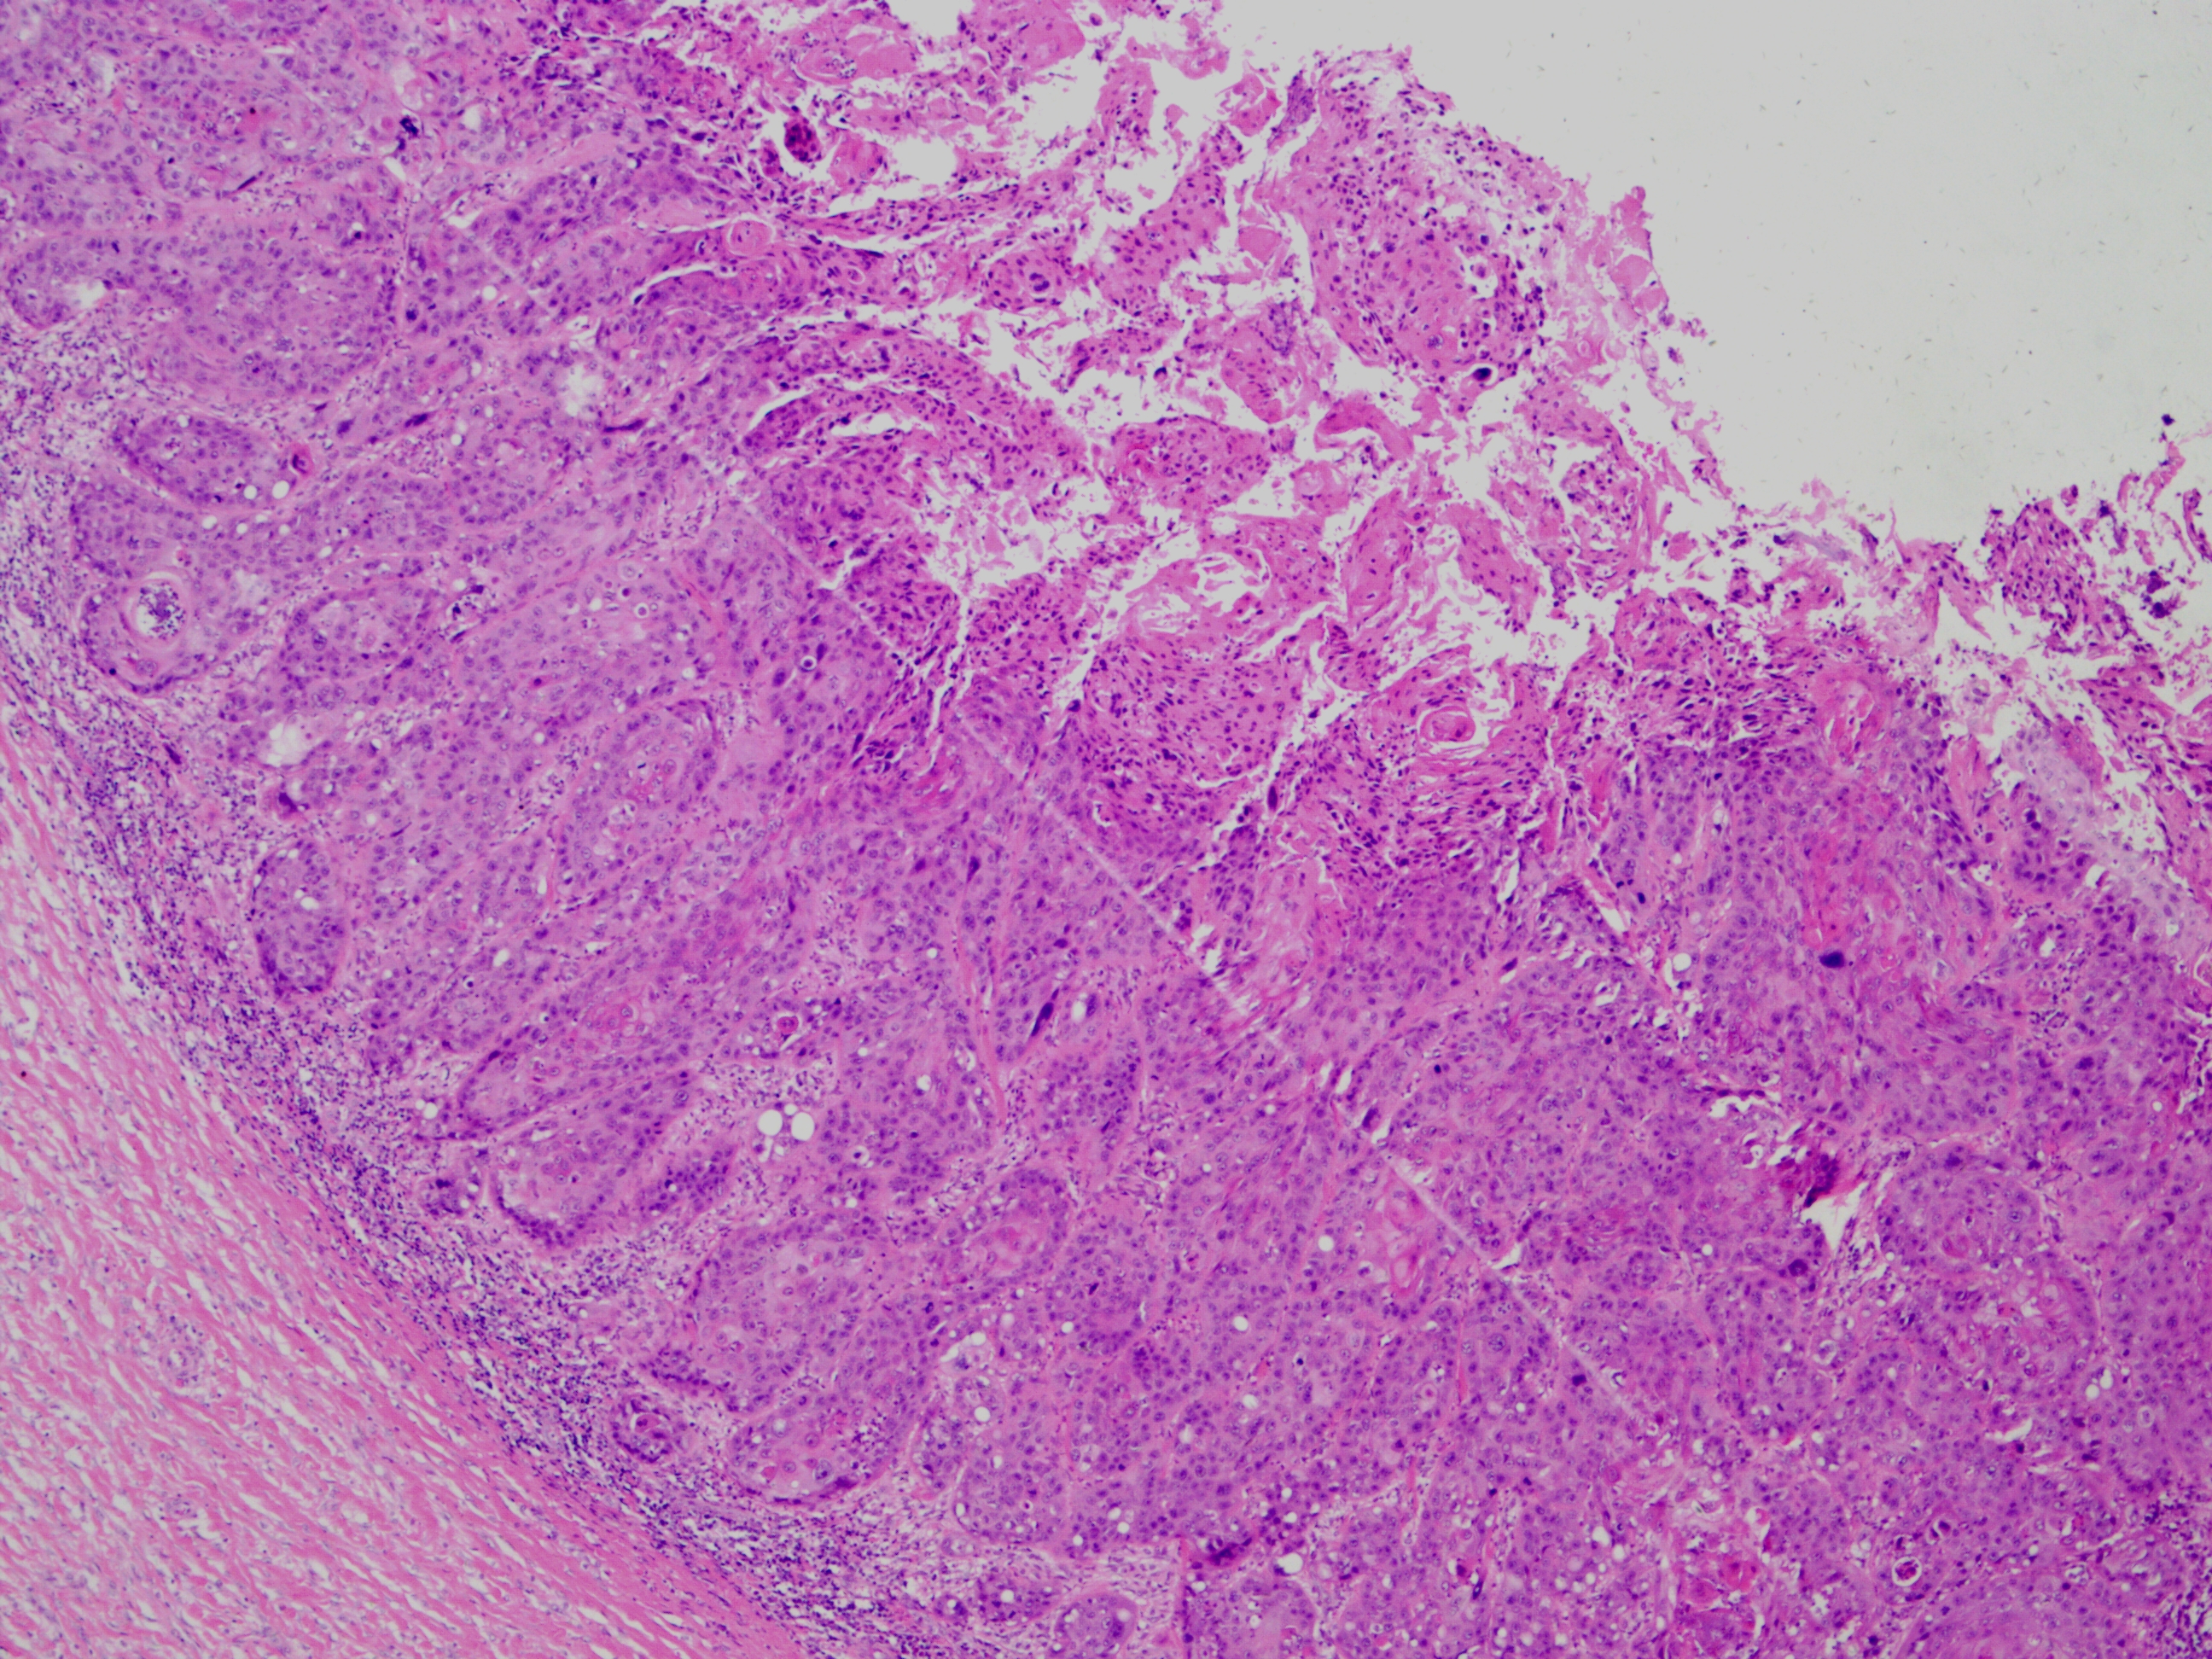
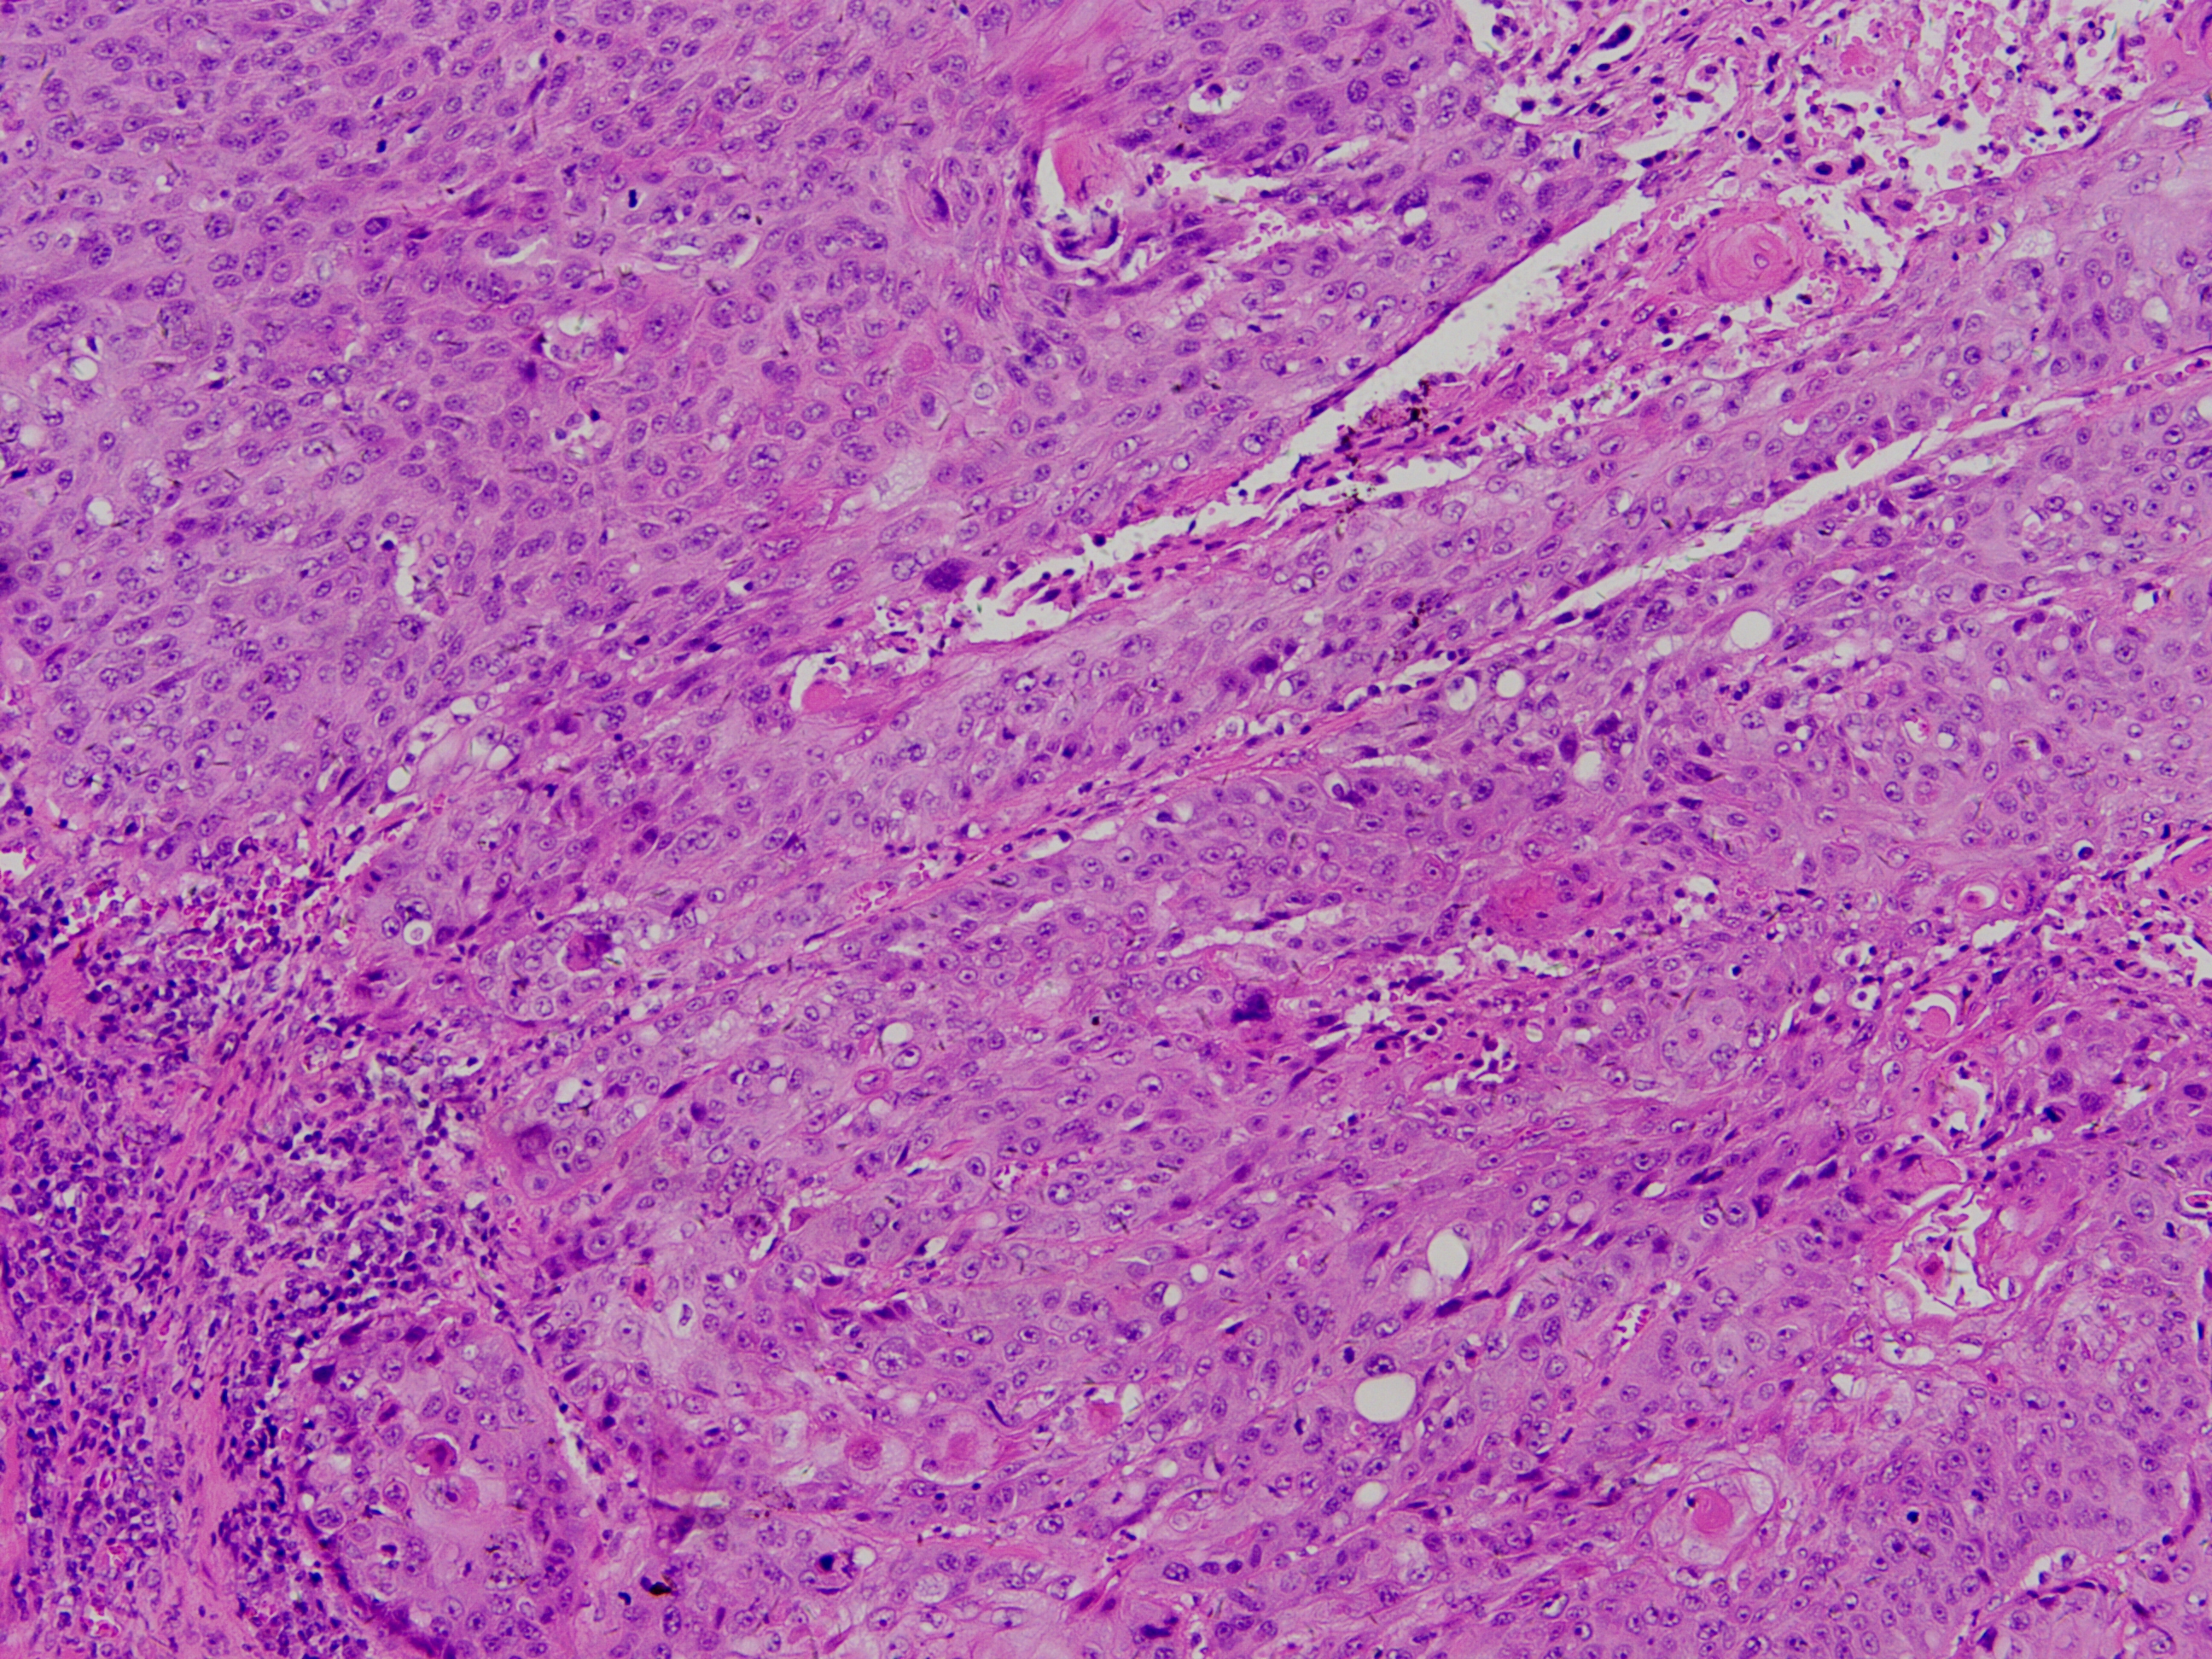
(H&E, original magnification x100)
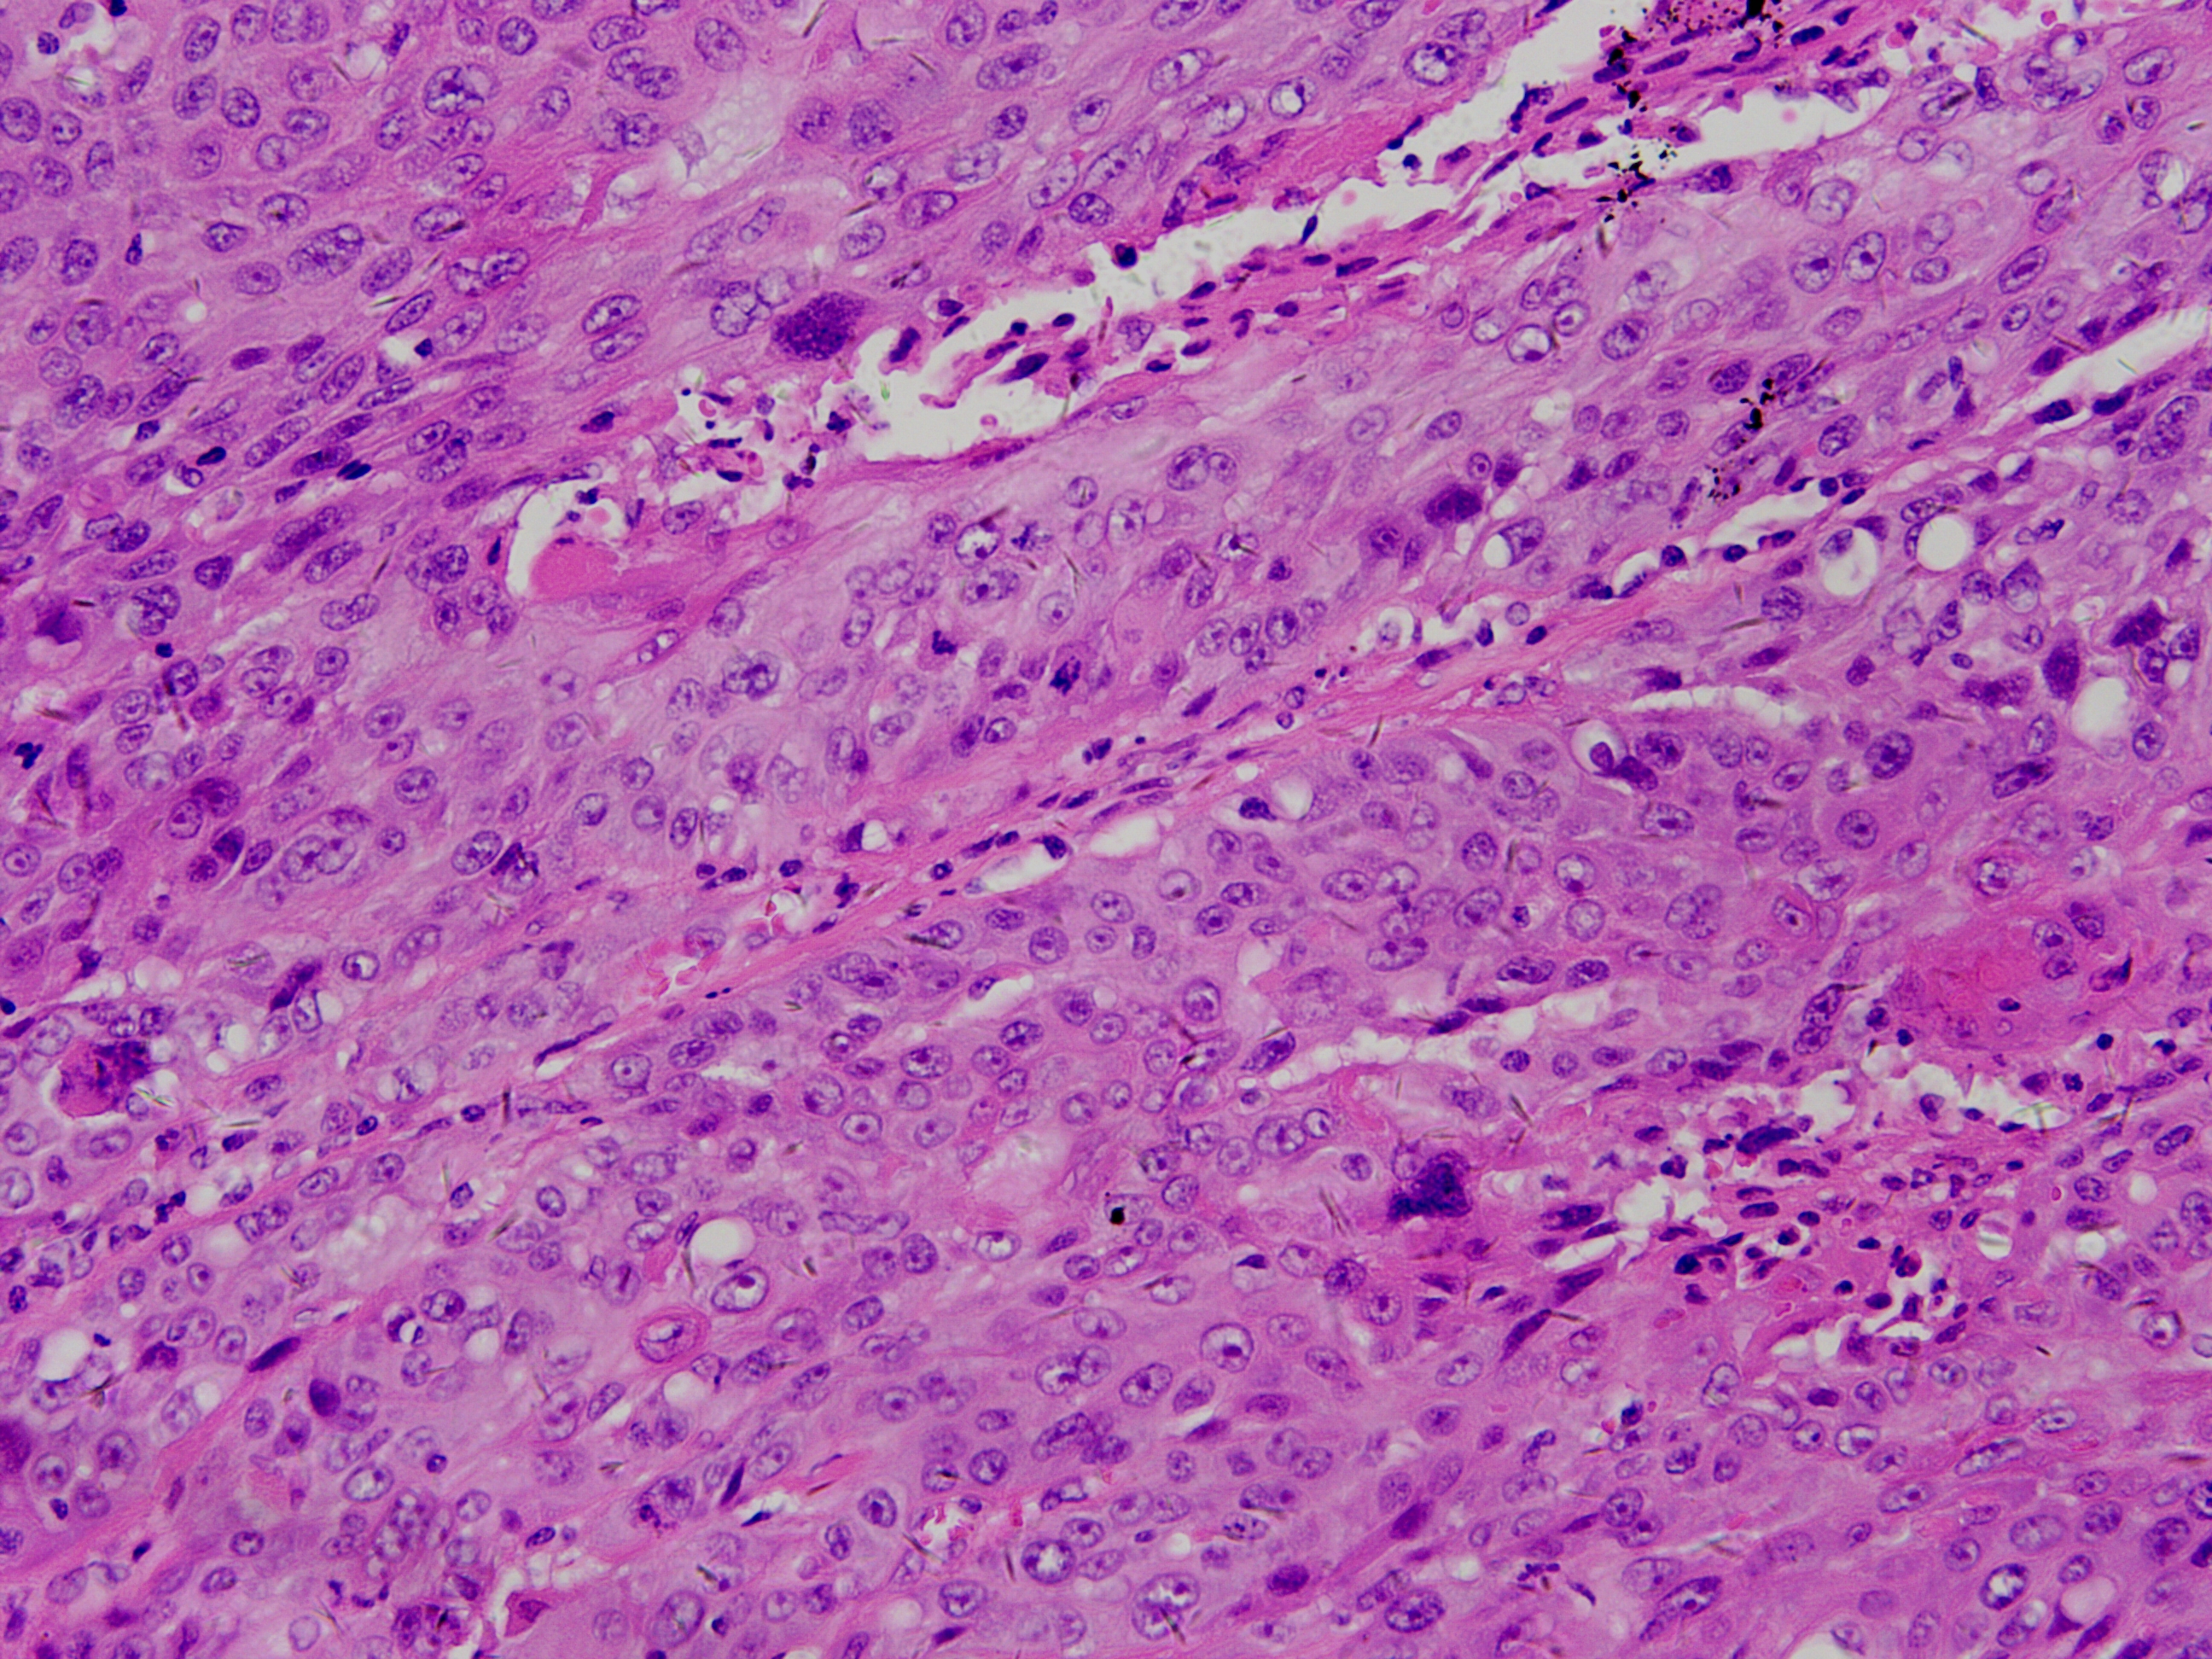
(H&E, original magnification x200)
Histology of a lesion of the gingiva or jaw (H&E). The pathologist photographed the central part of the tumor.
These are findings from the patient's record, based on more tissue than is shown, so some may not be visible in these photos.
The recorded diagnosis is moderately differentiated oral squamous cell carcinoma. The record shows no vascular invasion, perineural invasion or regional lymph node metastasis. The record gives the surgical margin as positive.